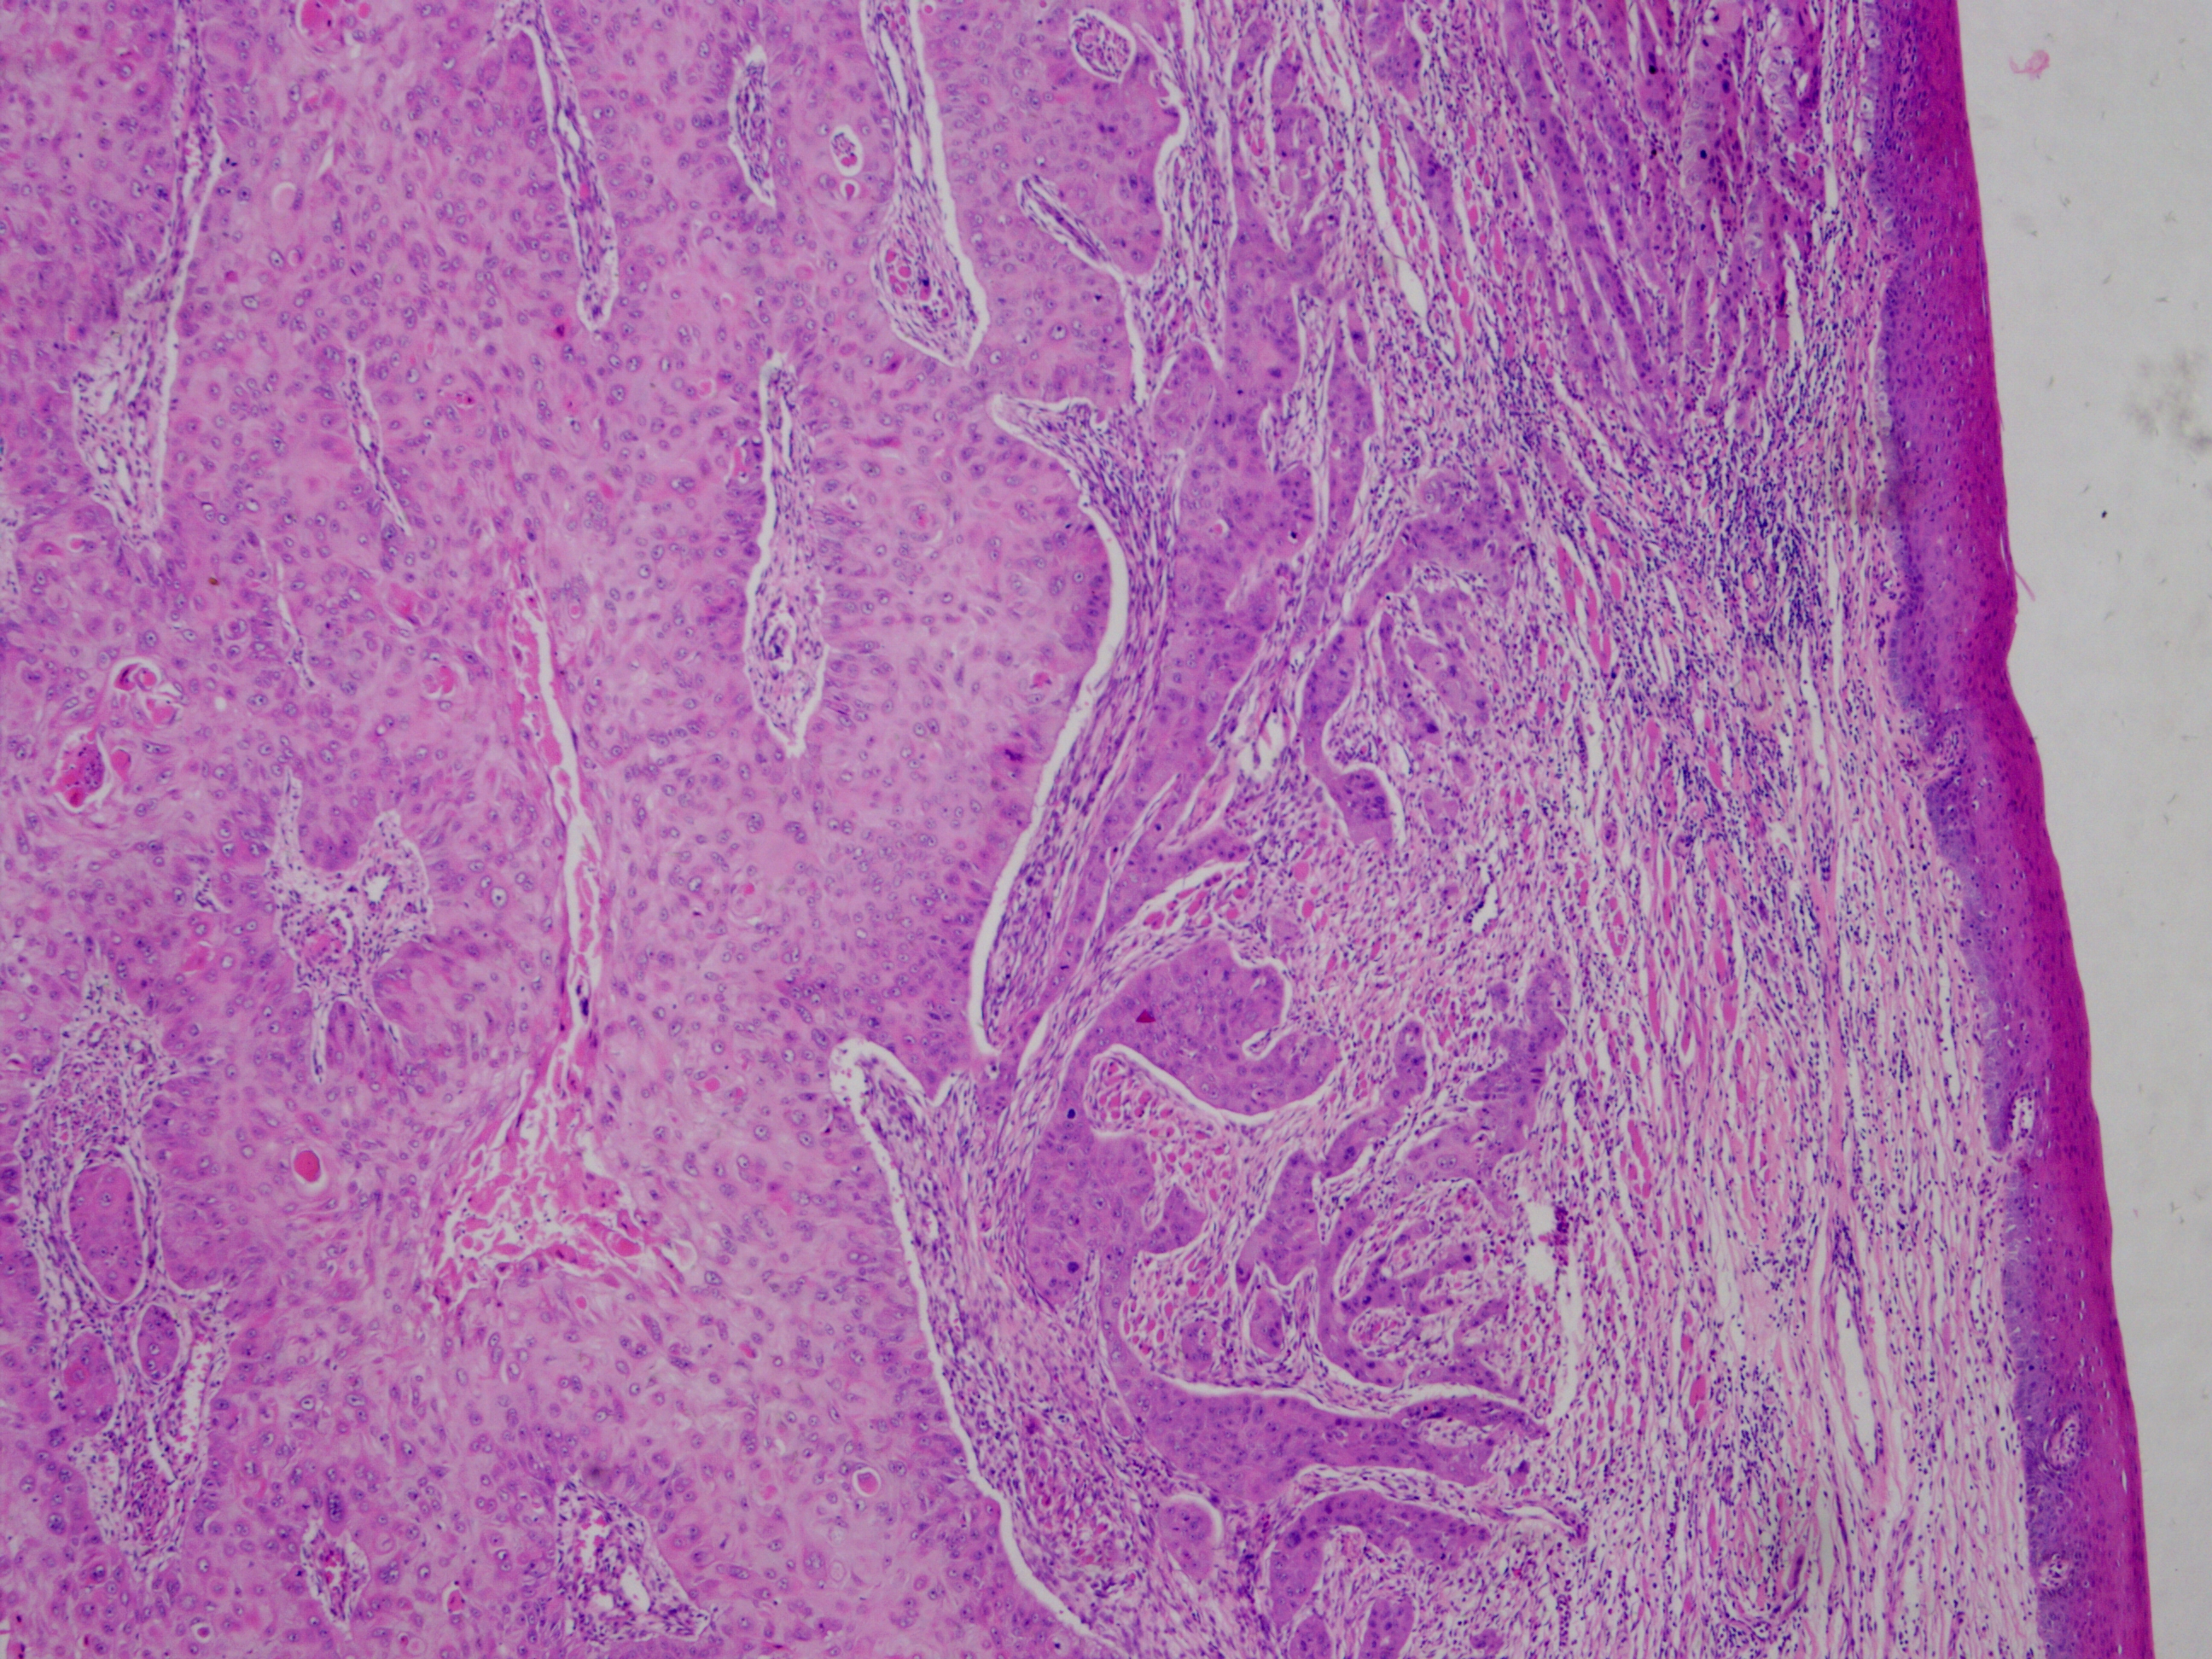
Figure 1. H&E, original magnification ×40.
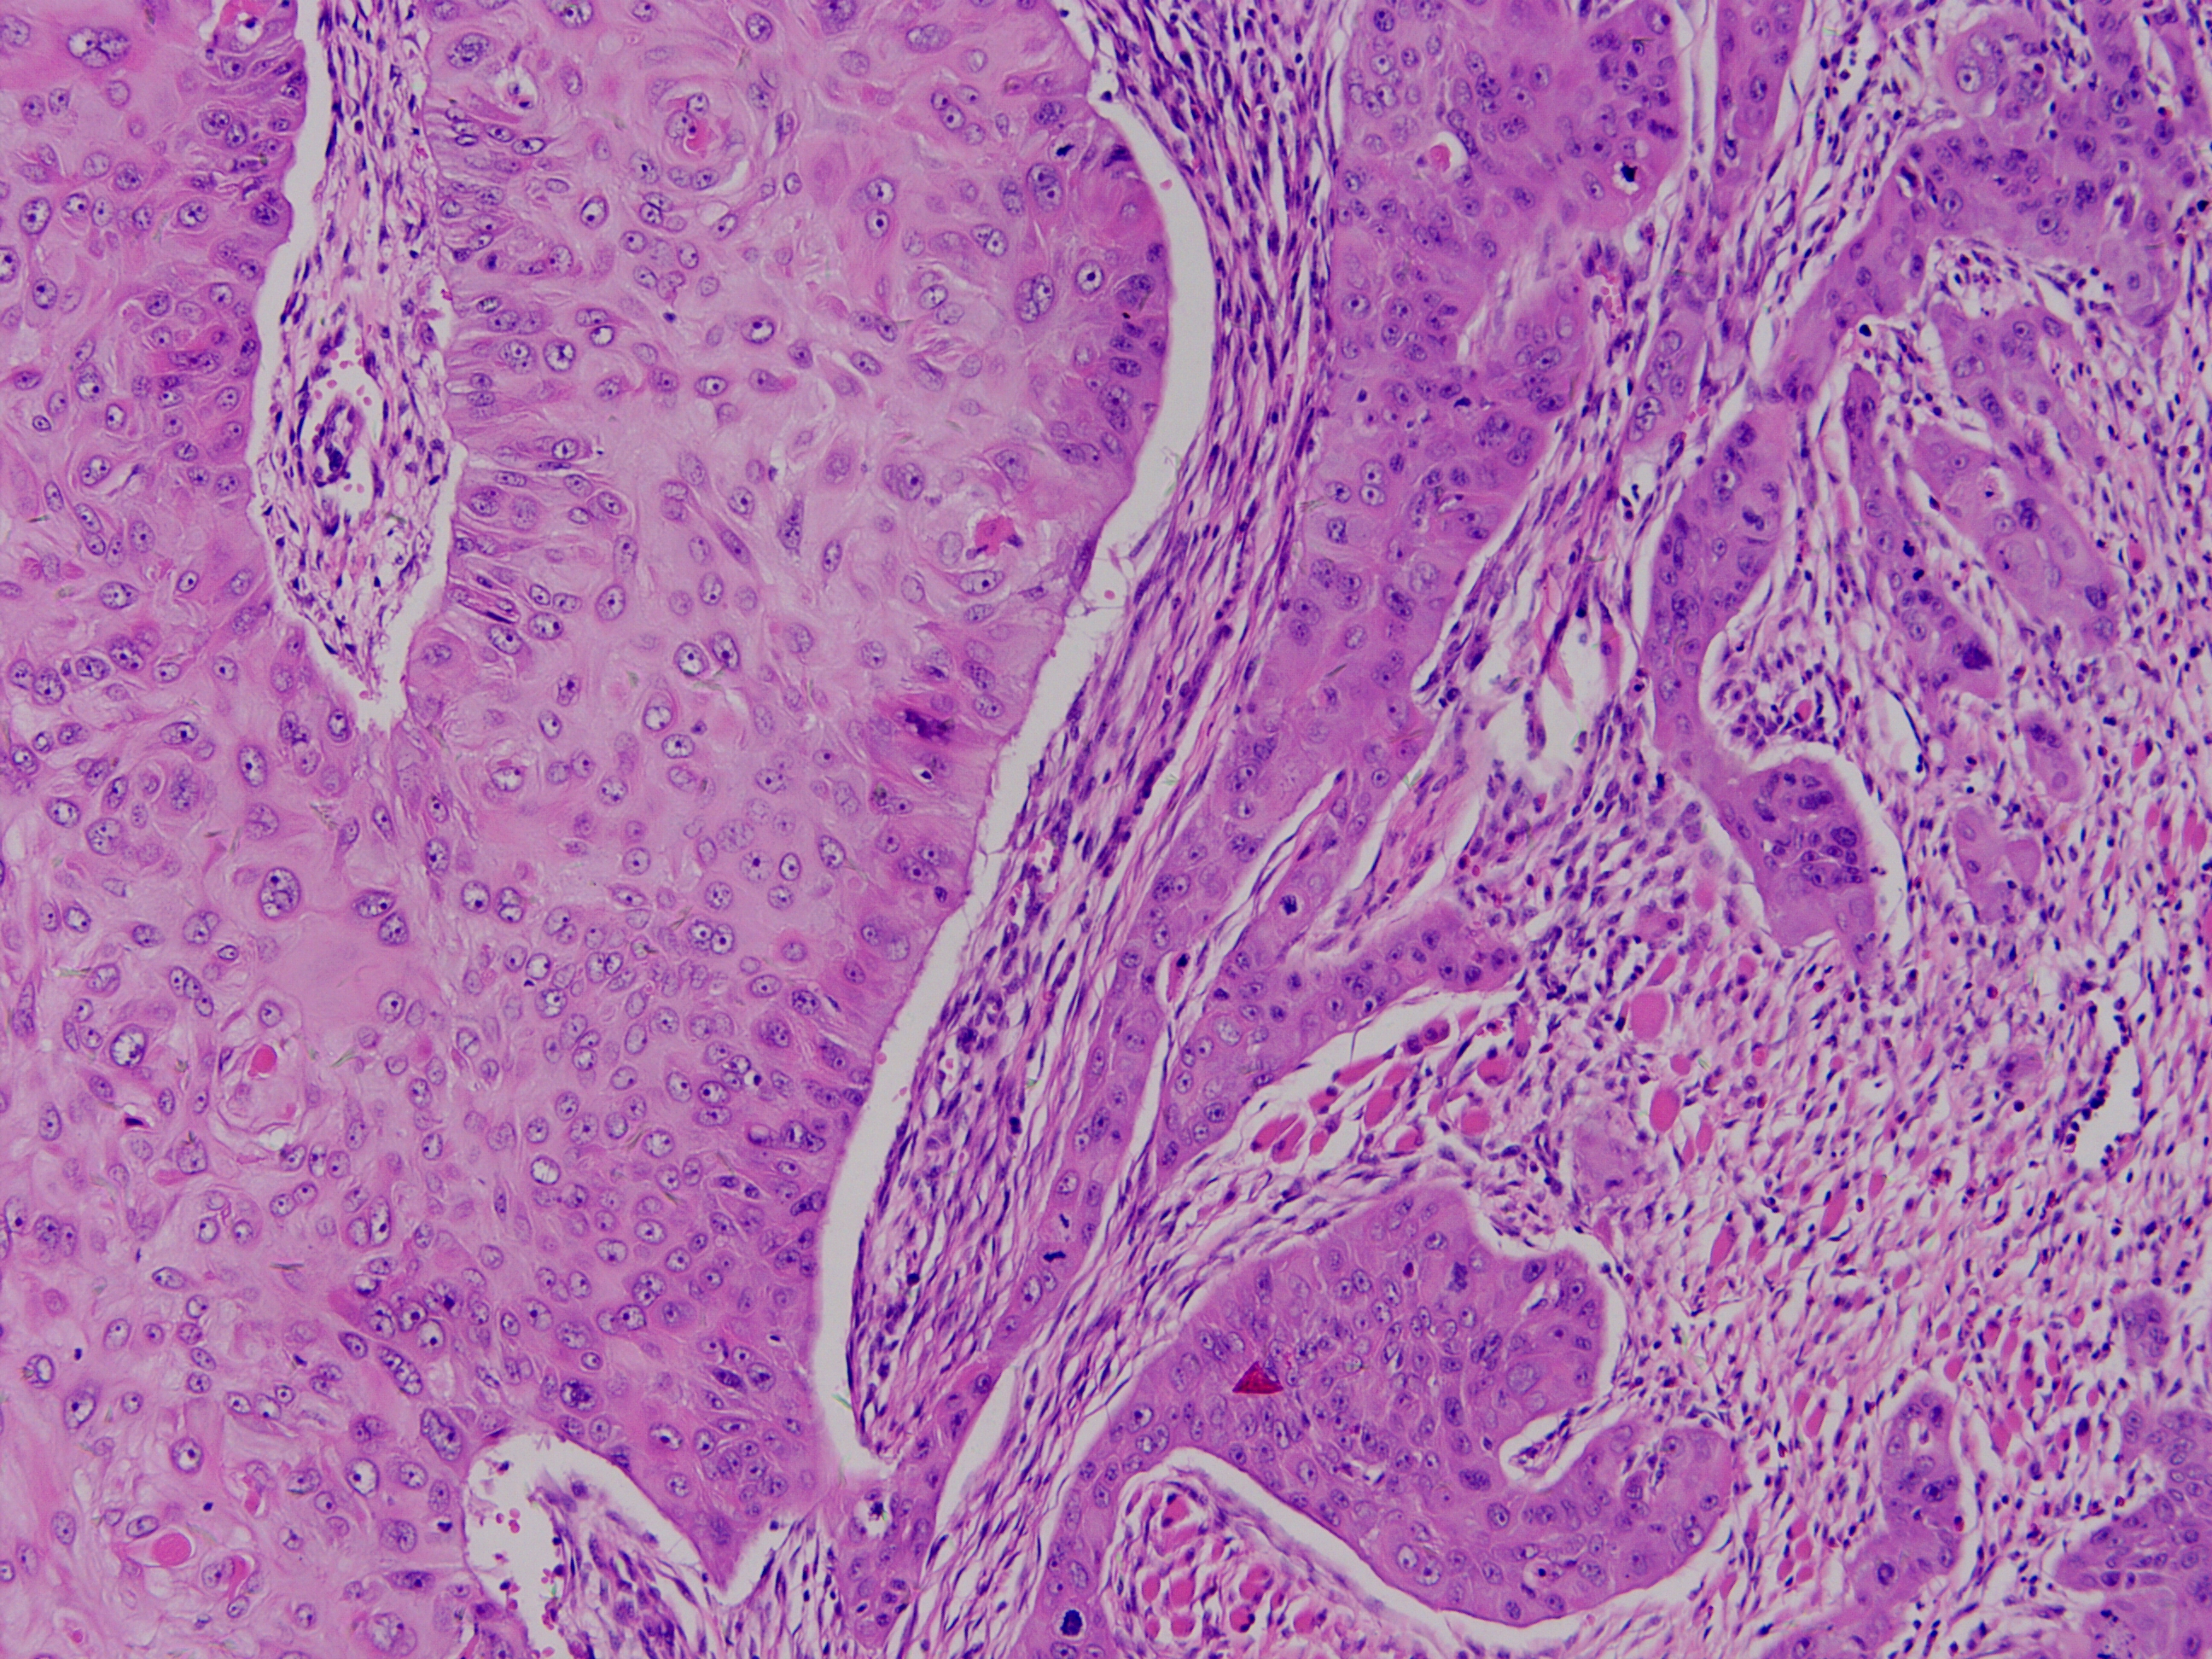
Figure 2. H&E, original magnification ×100.
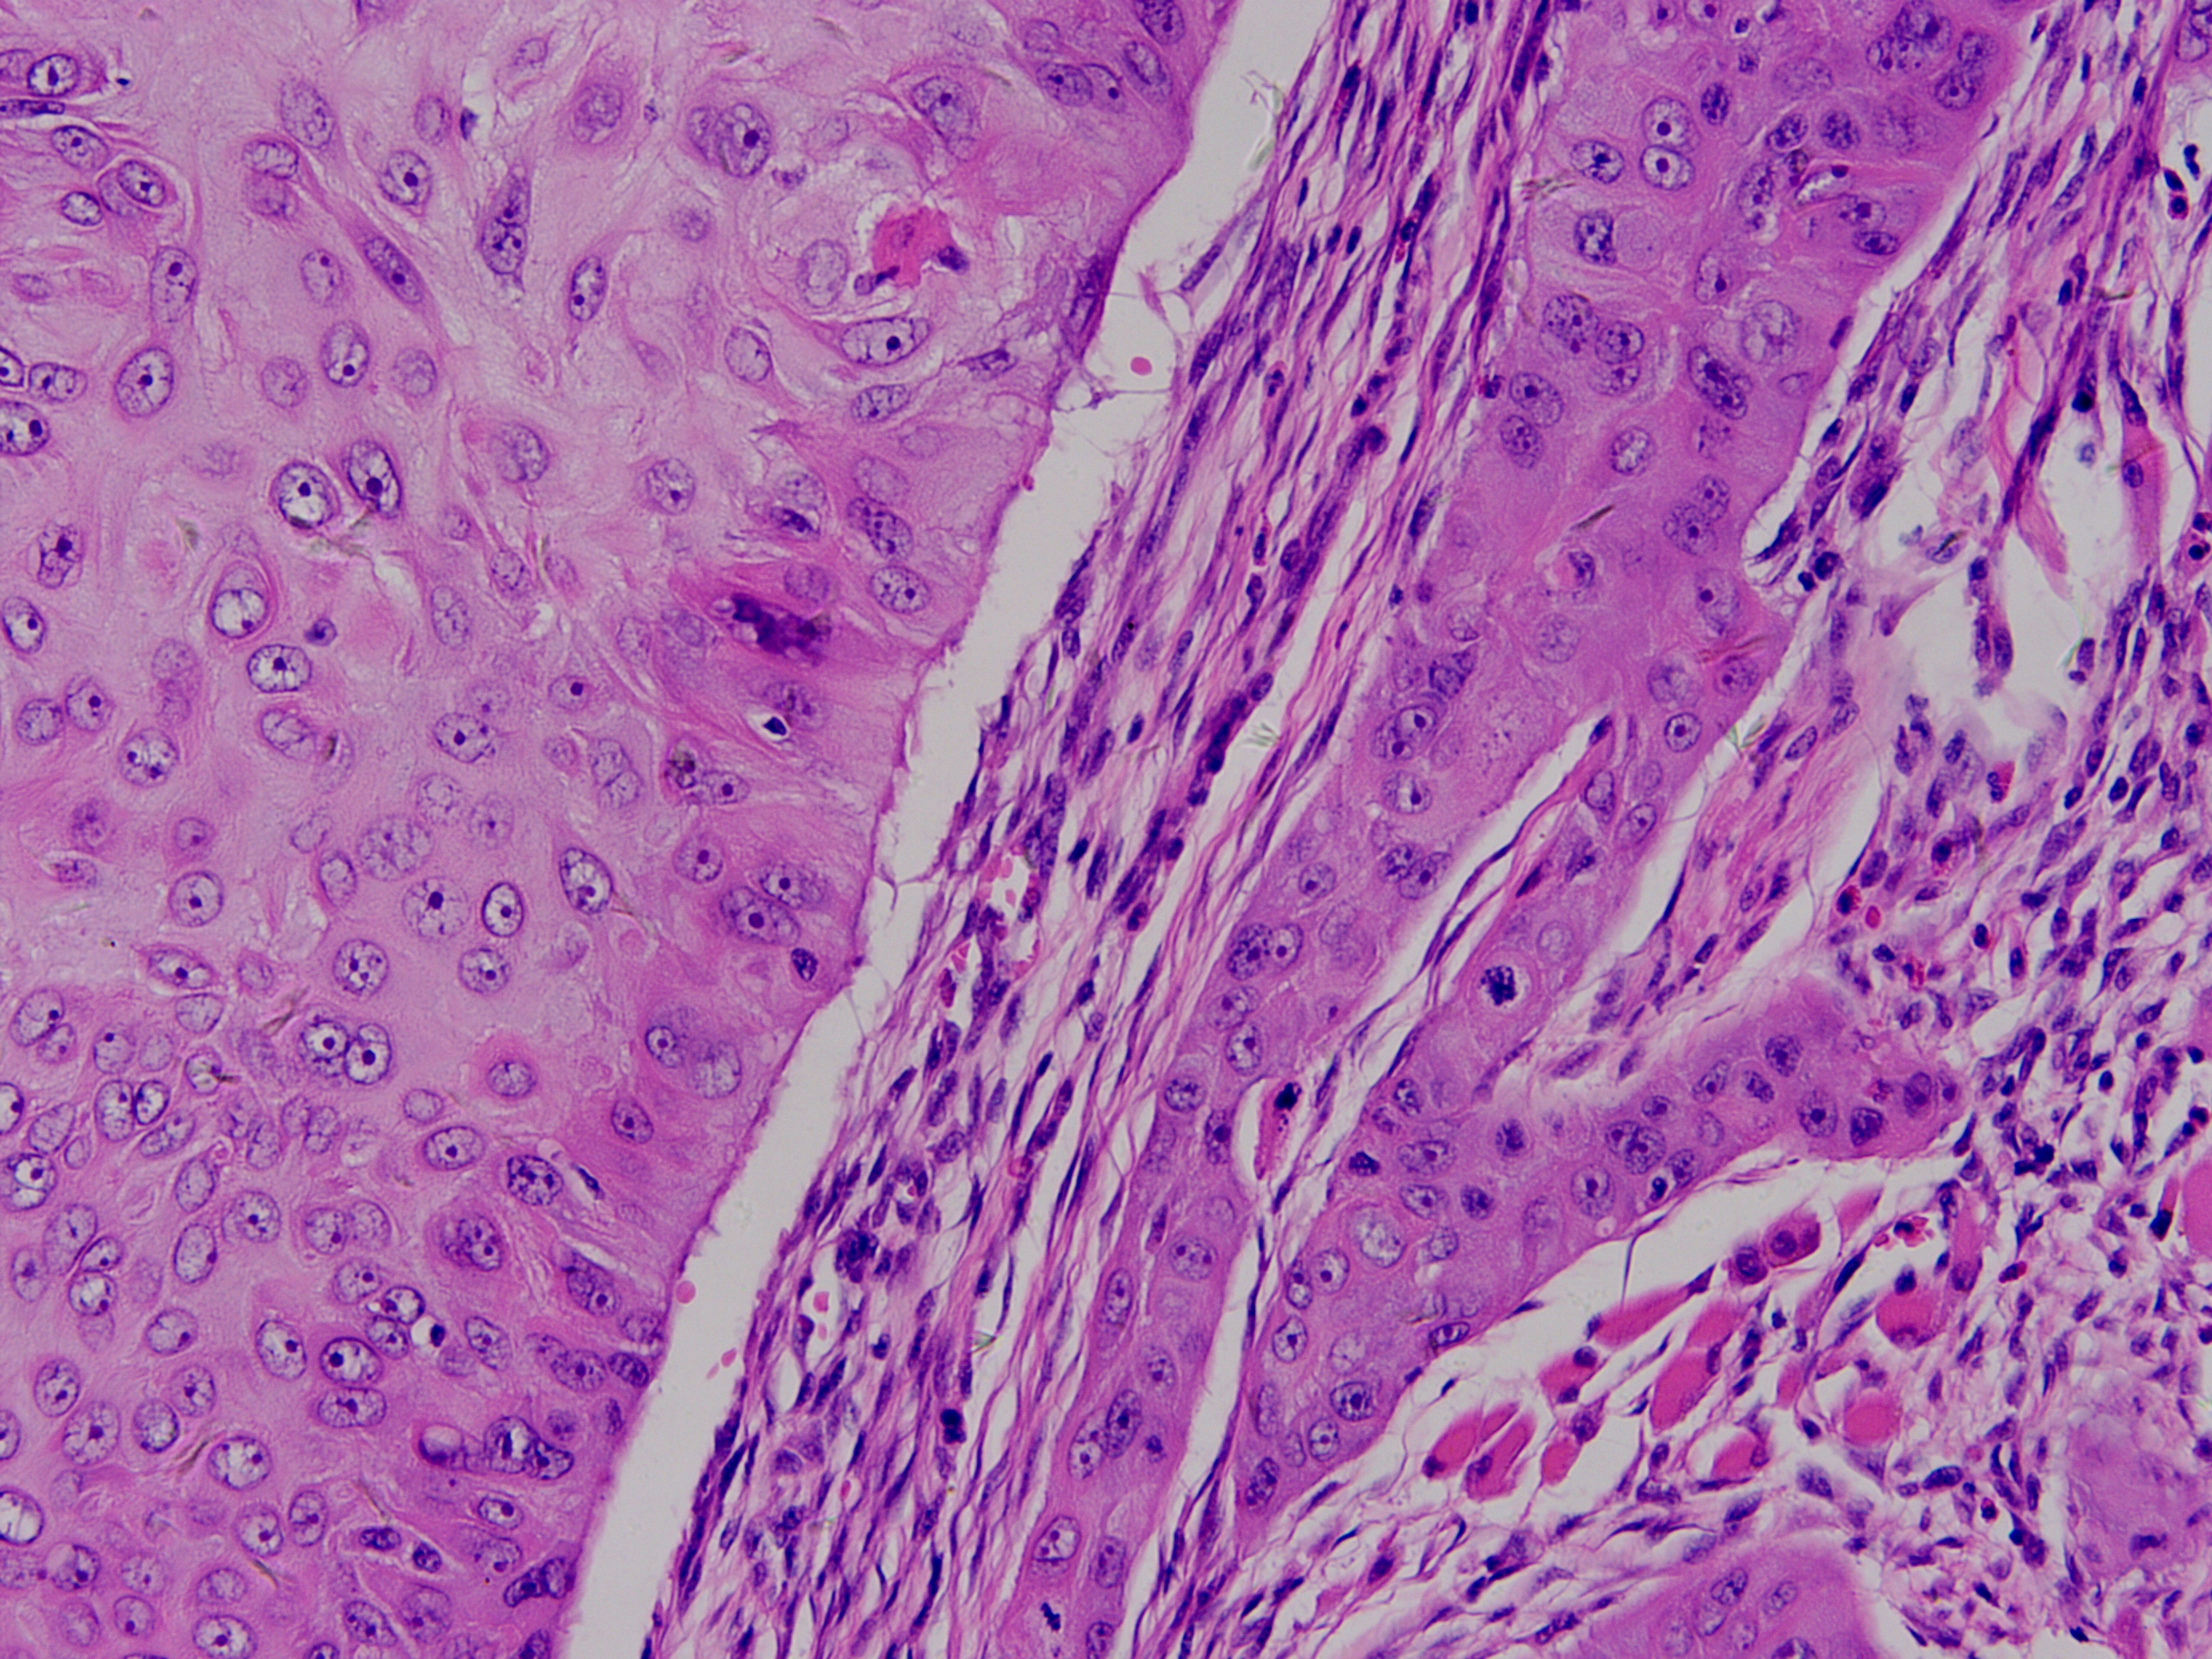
Figure 3. H&E, original magnification ×200.
Three views of one area: a lesion removed from the tongue, stained with H&E, showing the lesion.
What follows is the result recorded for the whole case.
{"diagnosis": "oral squamous cell carcinoma", "differentiation": "moderately differentiated"}